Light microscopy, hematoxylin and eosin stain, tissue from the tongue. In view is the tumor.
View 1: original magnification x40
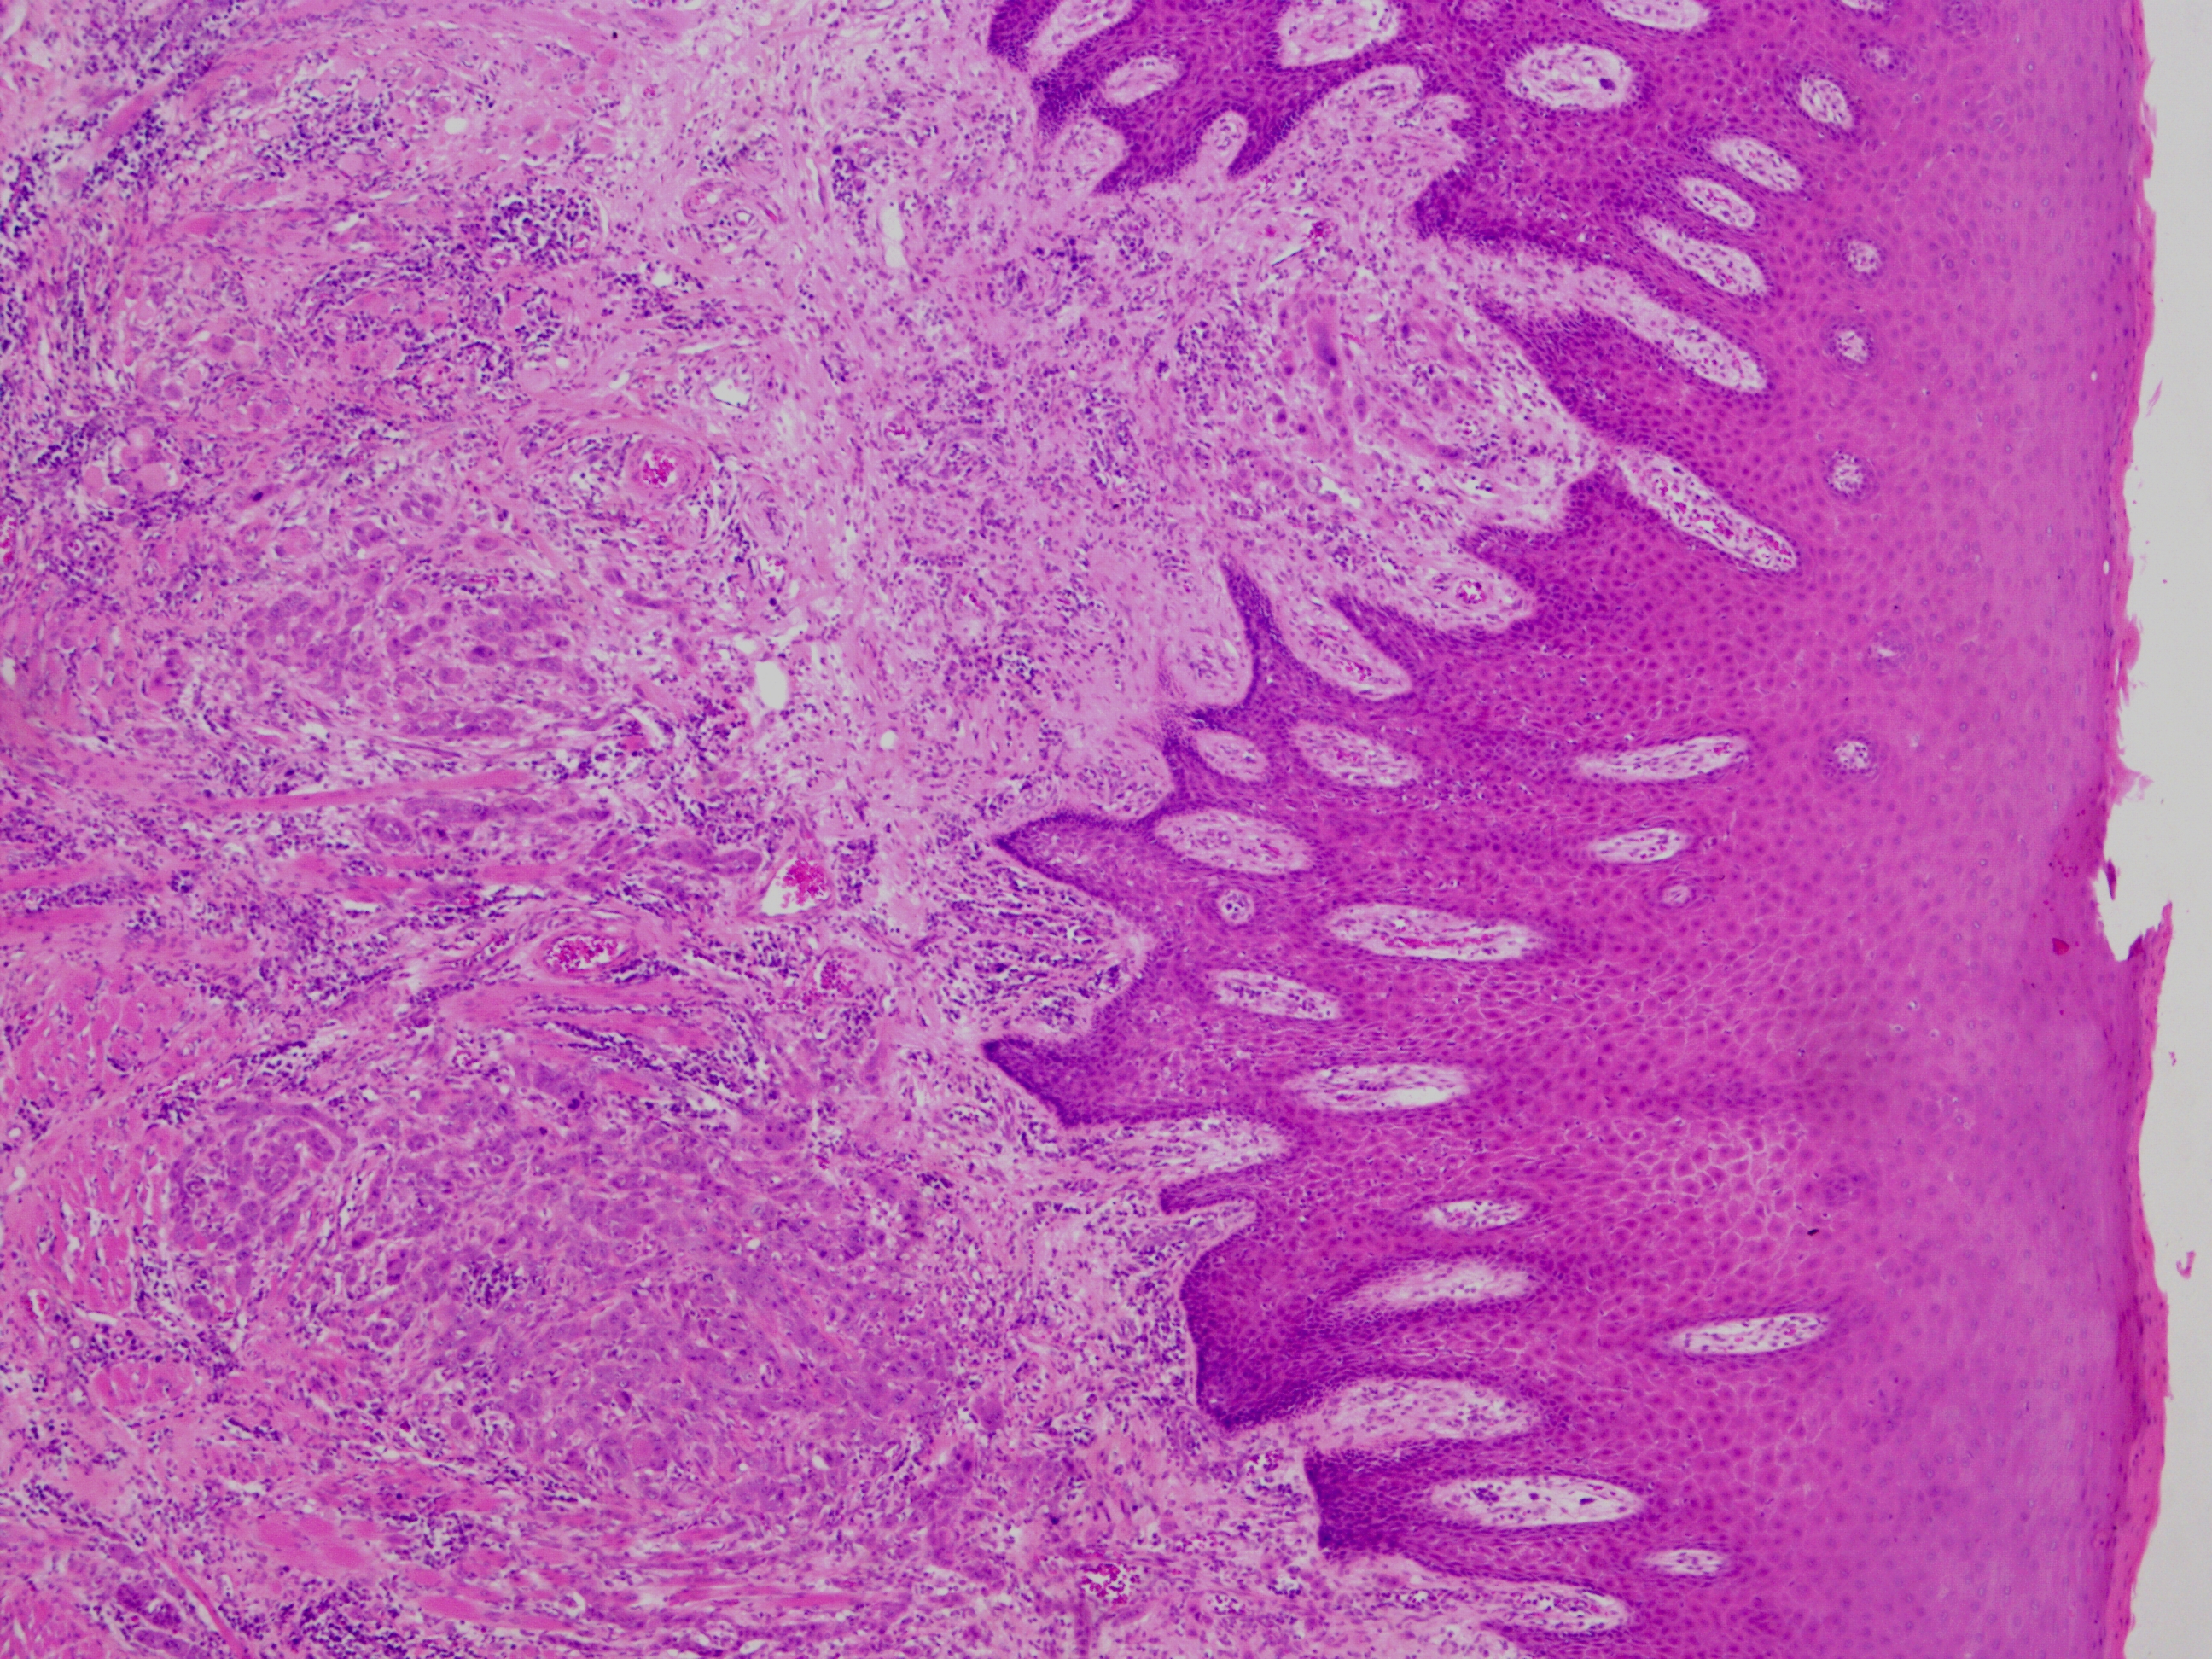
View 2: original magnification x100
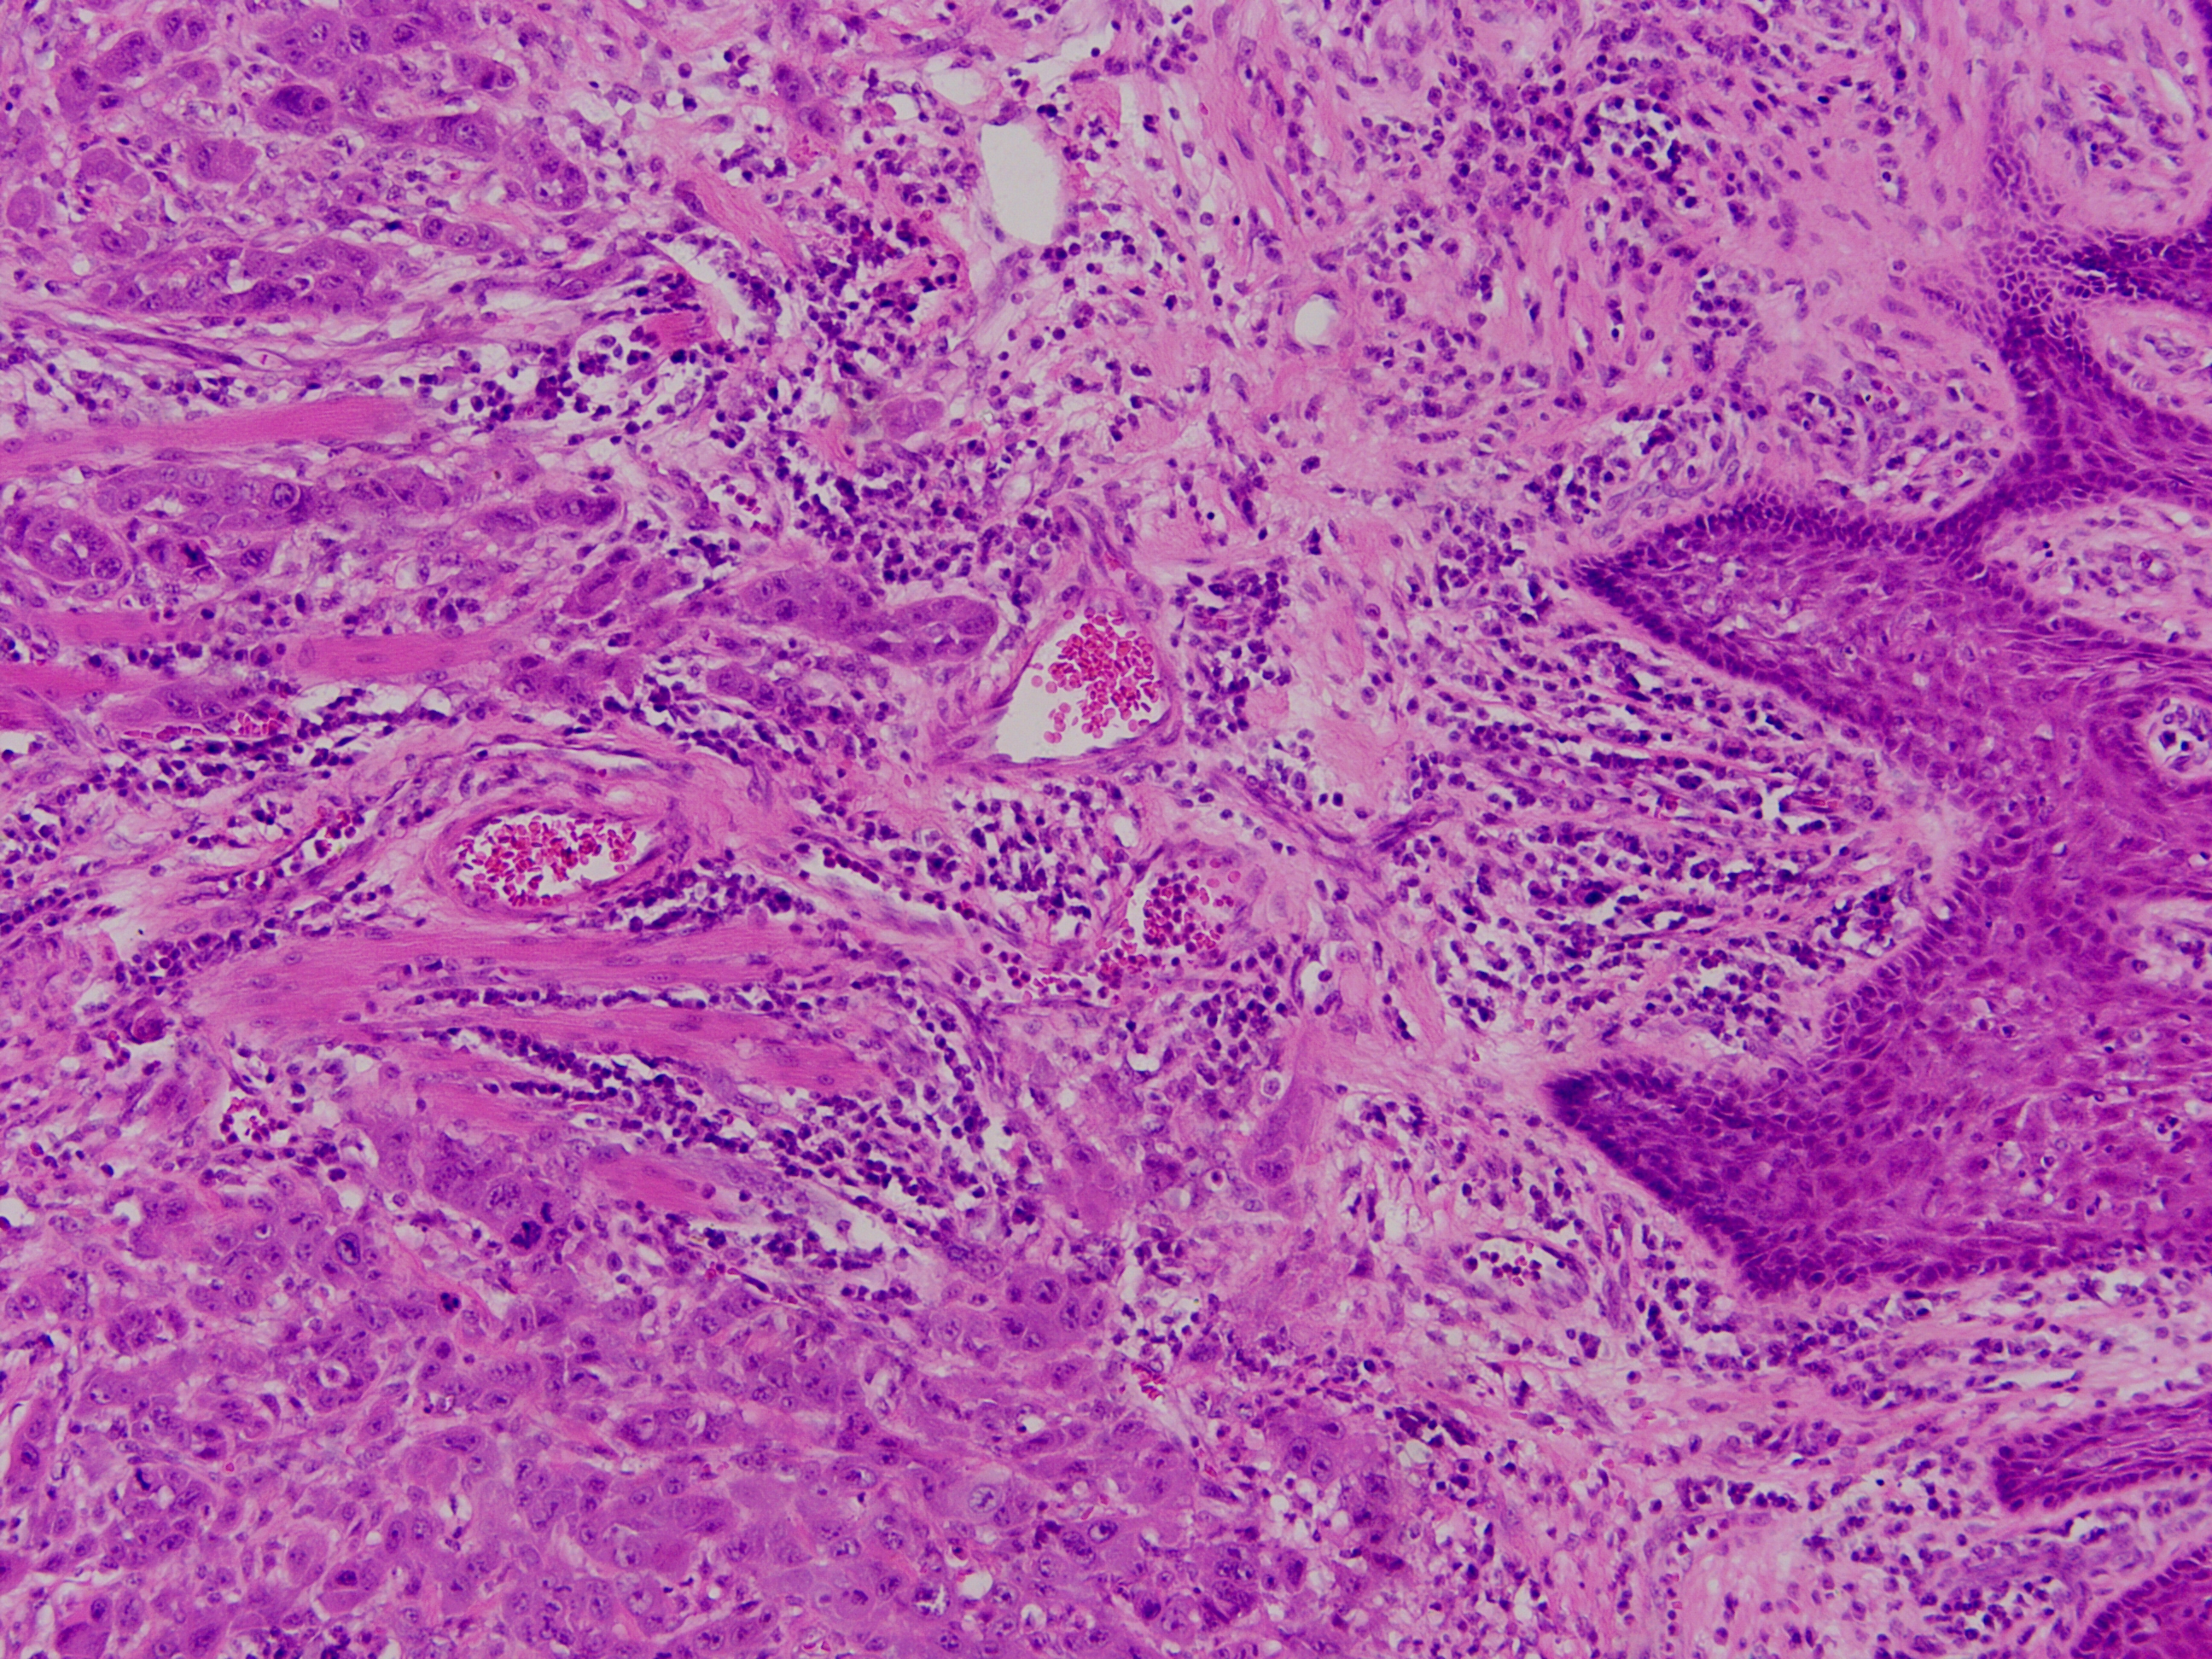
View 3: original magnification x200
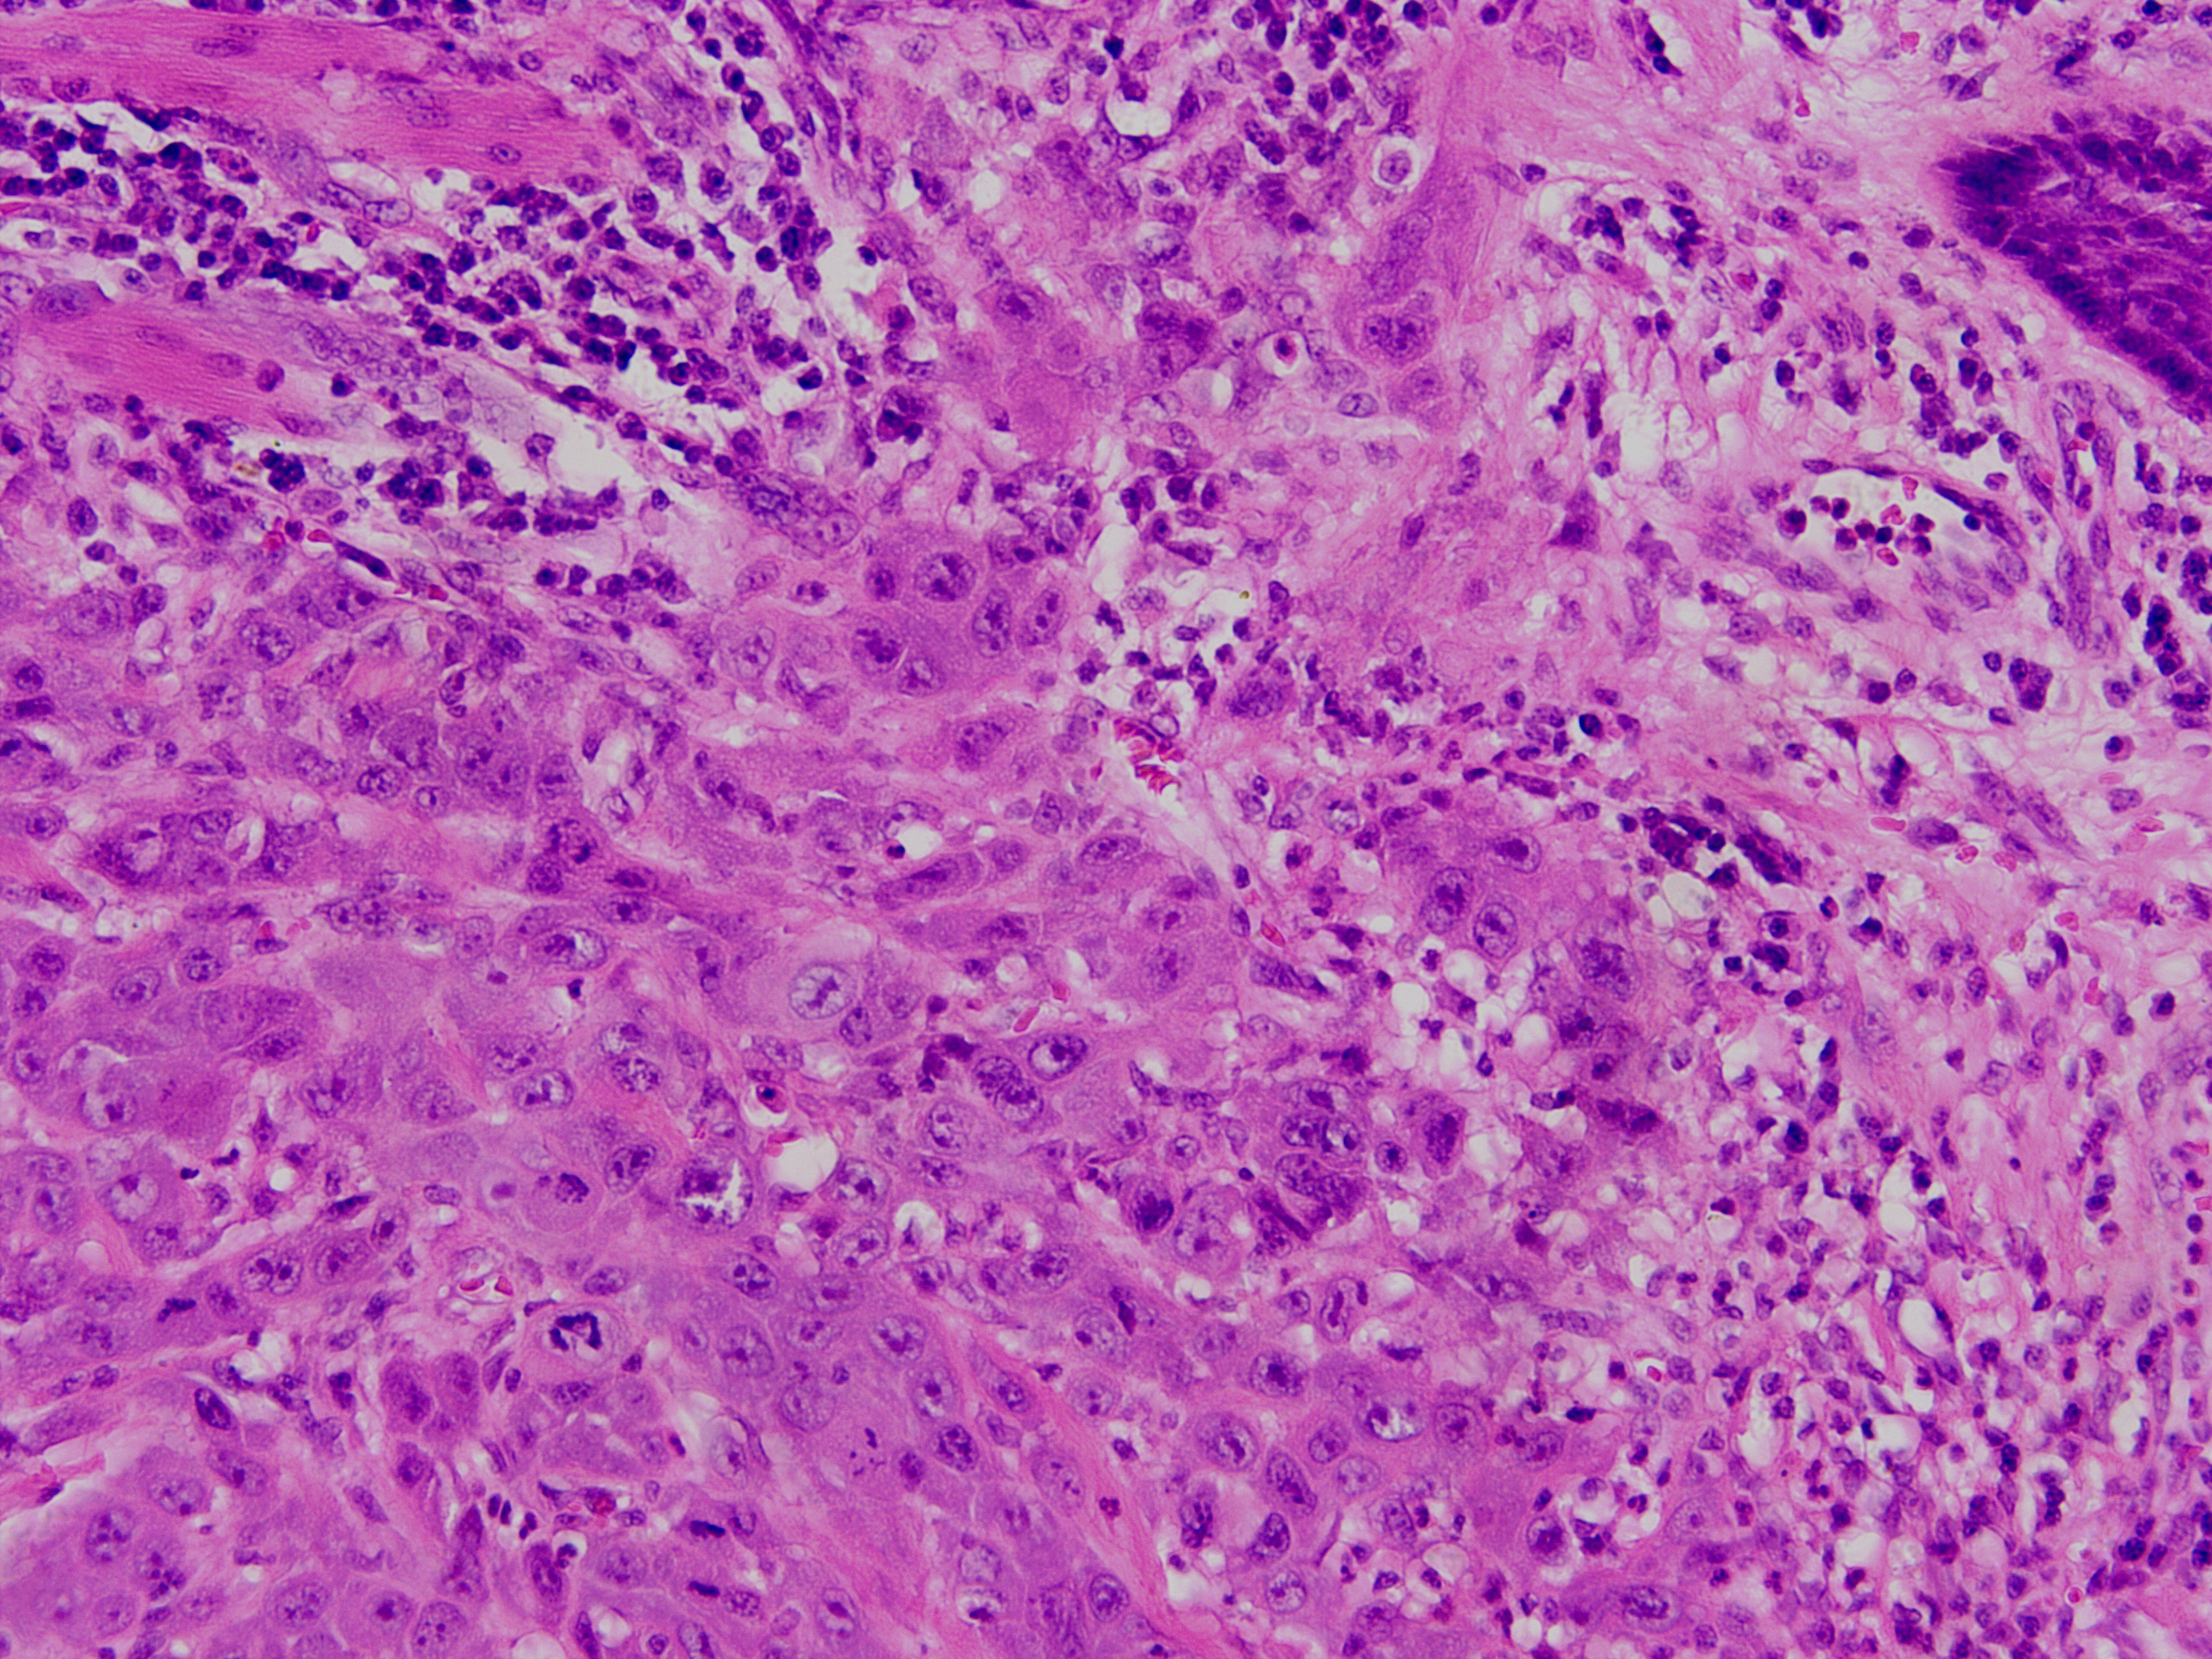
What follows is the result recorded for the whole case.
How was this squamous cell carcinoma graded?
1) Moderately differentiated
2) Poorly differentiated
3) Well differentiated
Answer: 1) Moderately differentiated.